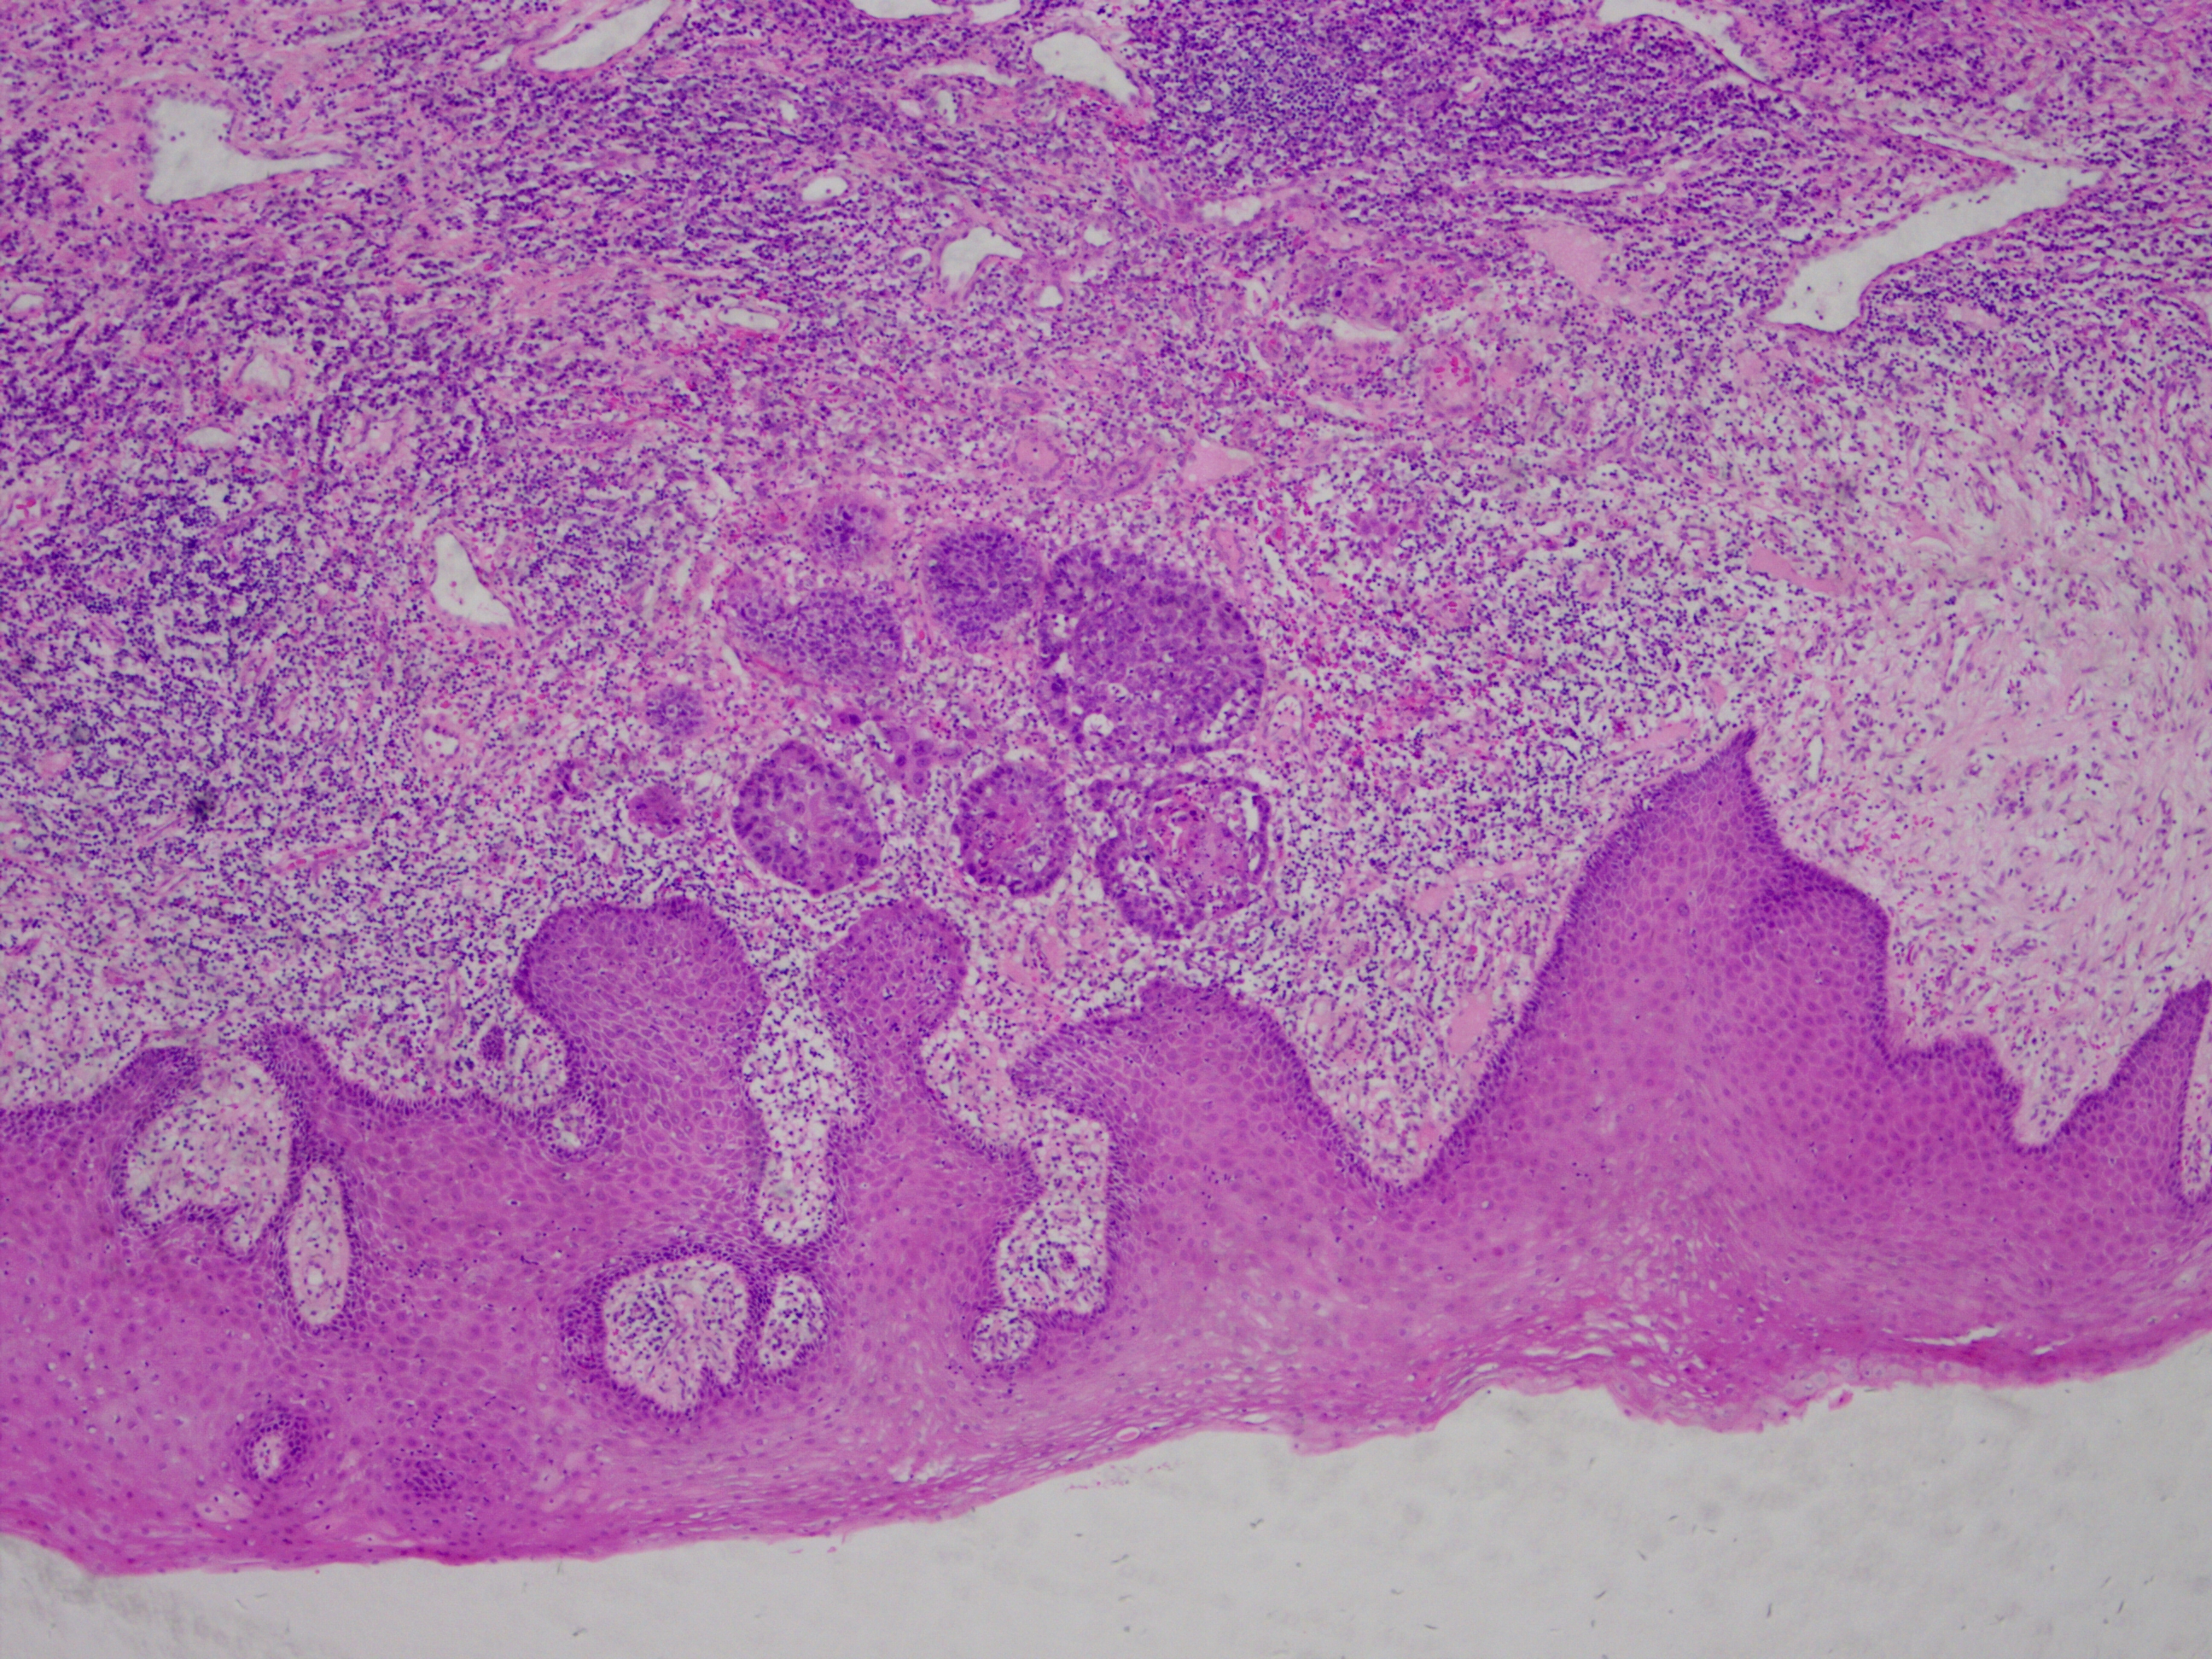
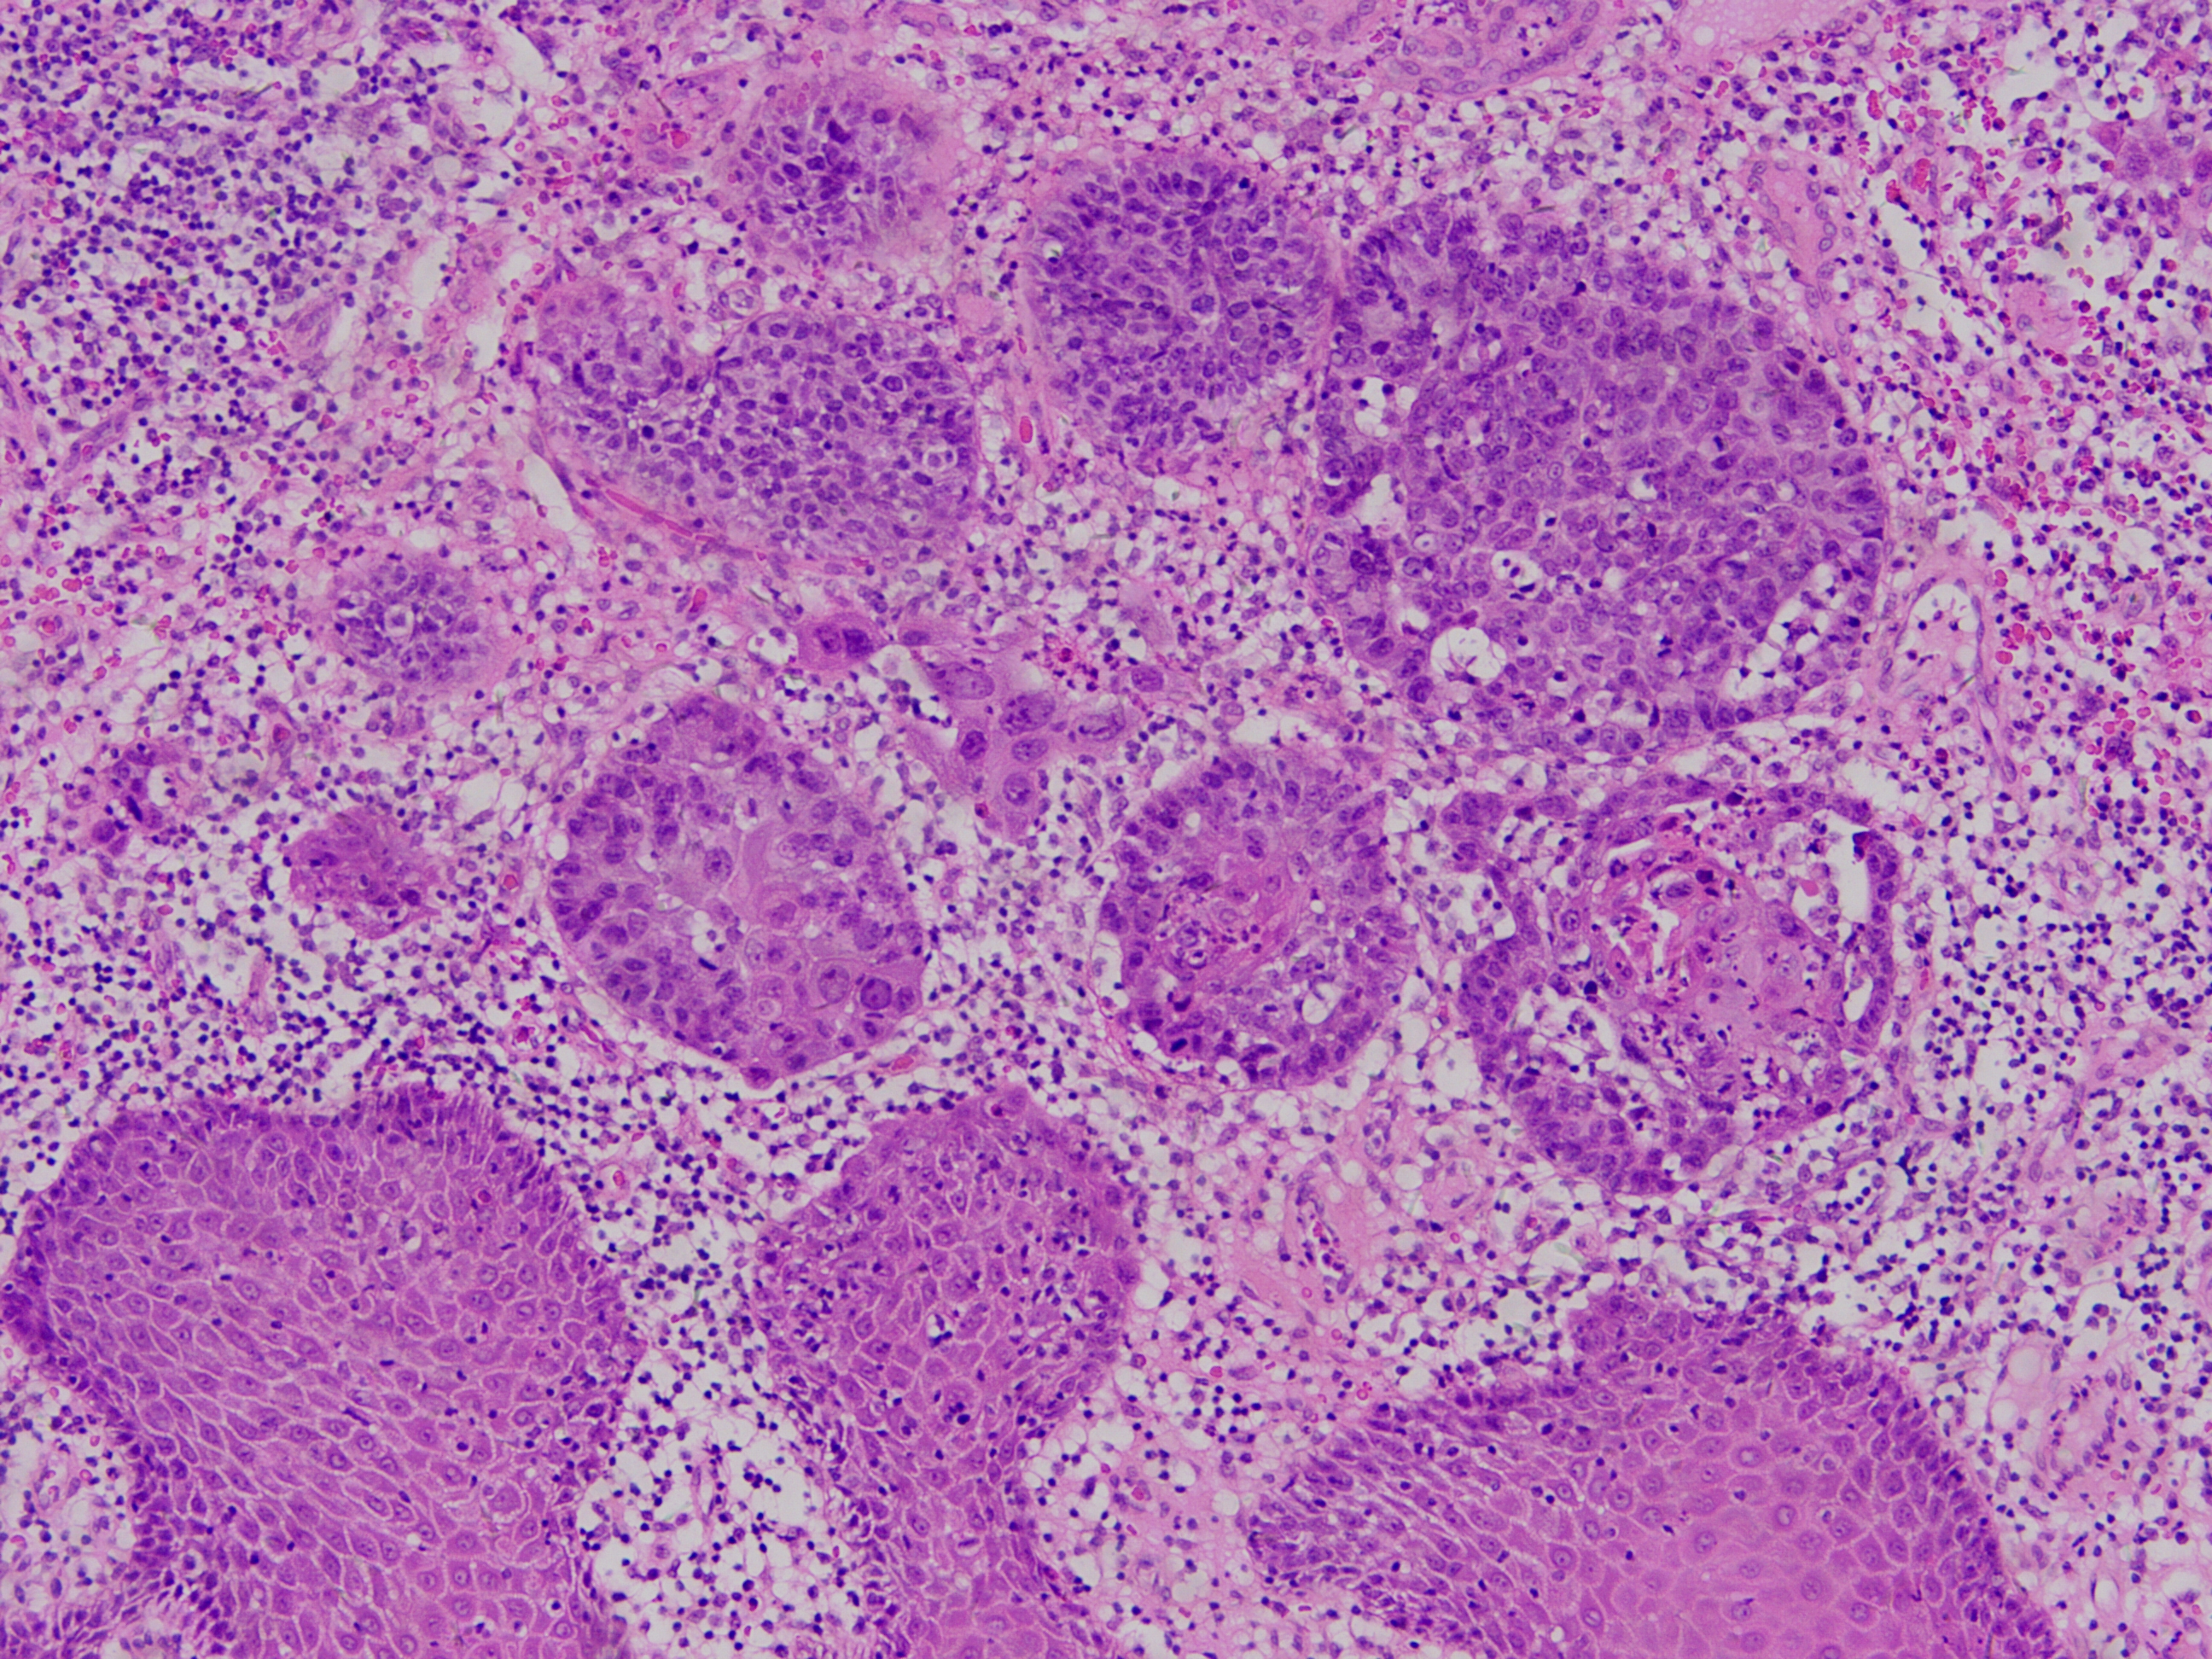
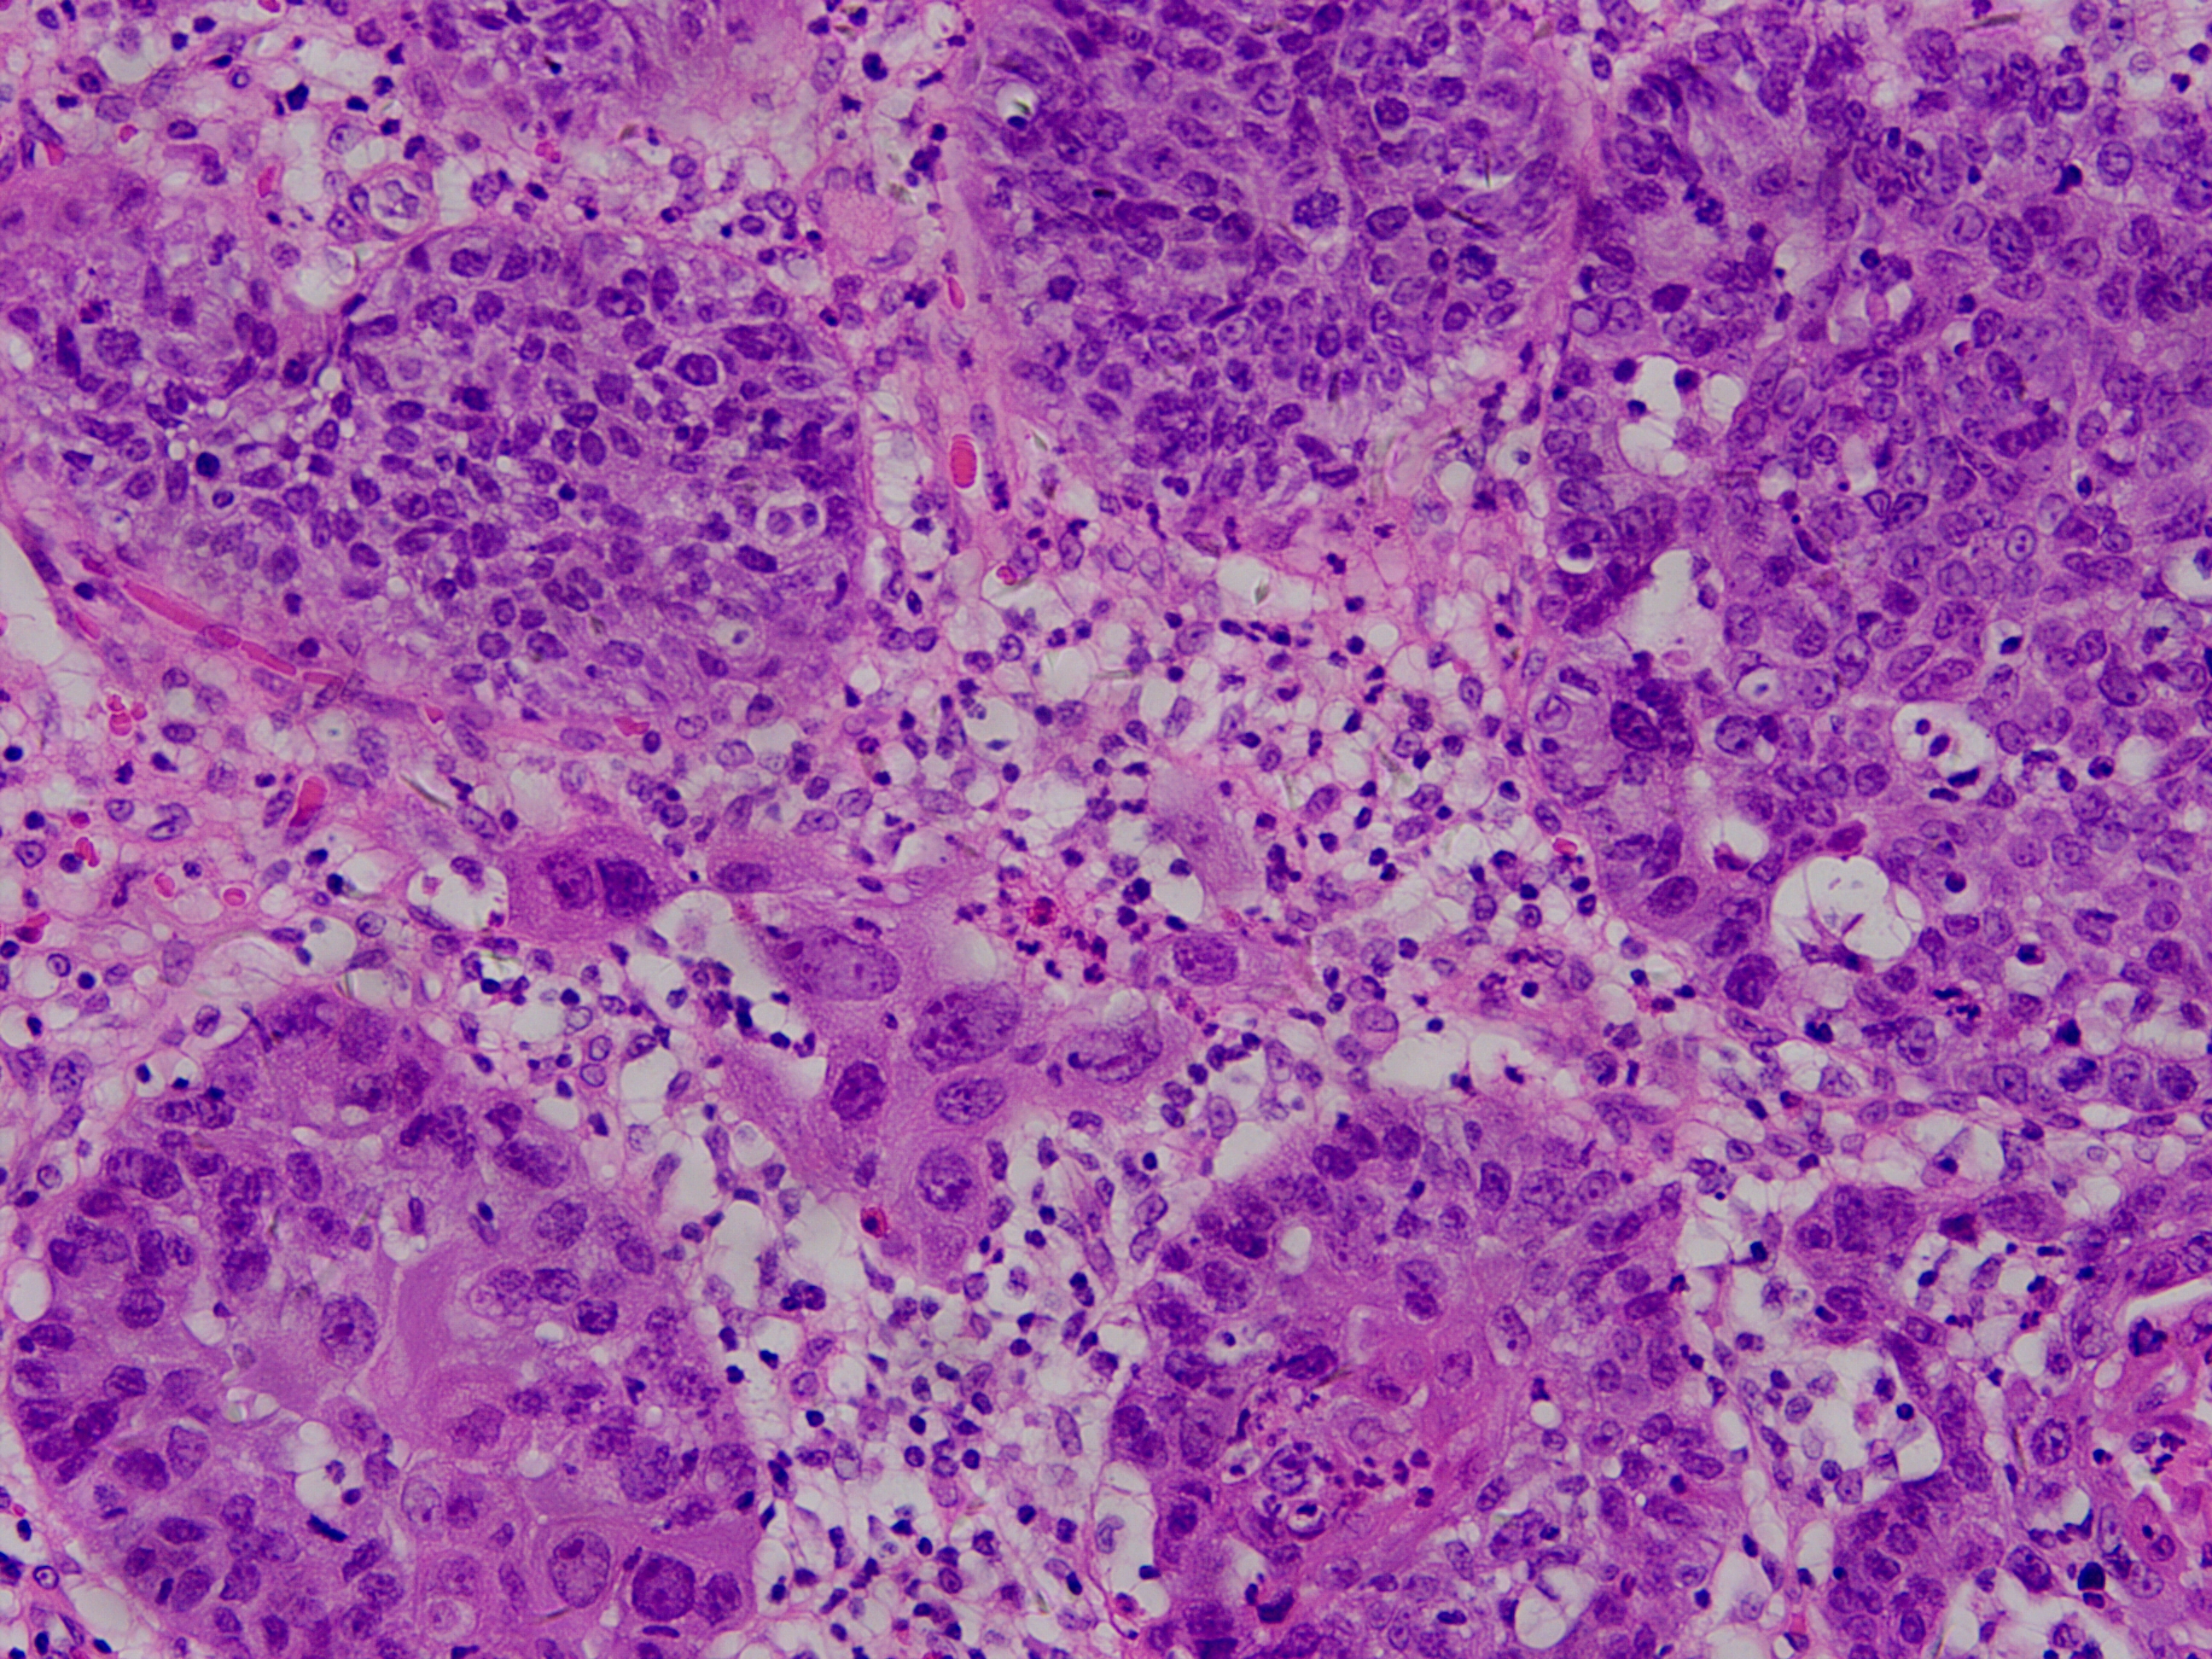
Paraffin section from the floor of the mouth, H&E: three microscope photos from the lesion at ×40, ×100 and ×200, in that order.
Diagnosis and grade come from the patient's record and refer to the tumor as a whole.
Diagnosis: oral squamous cell carcinoma
Tumor differentiation: moderately differentiated